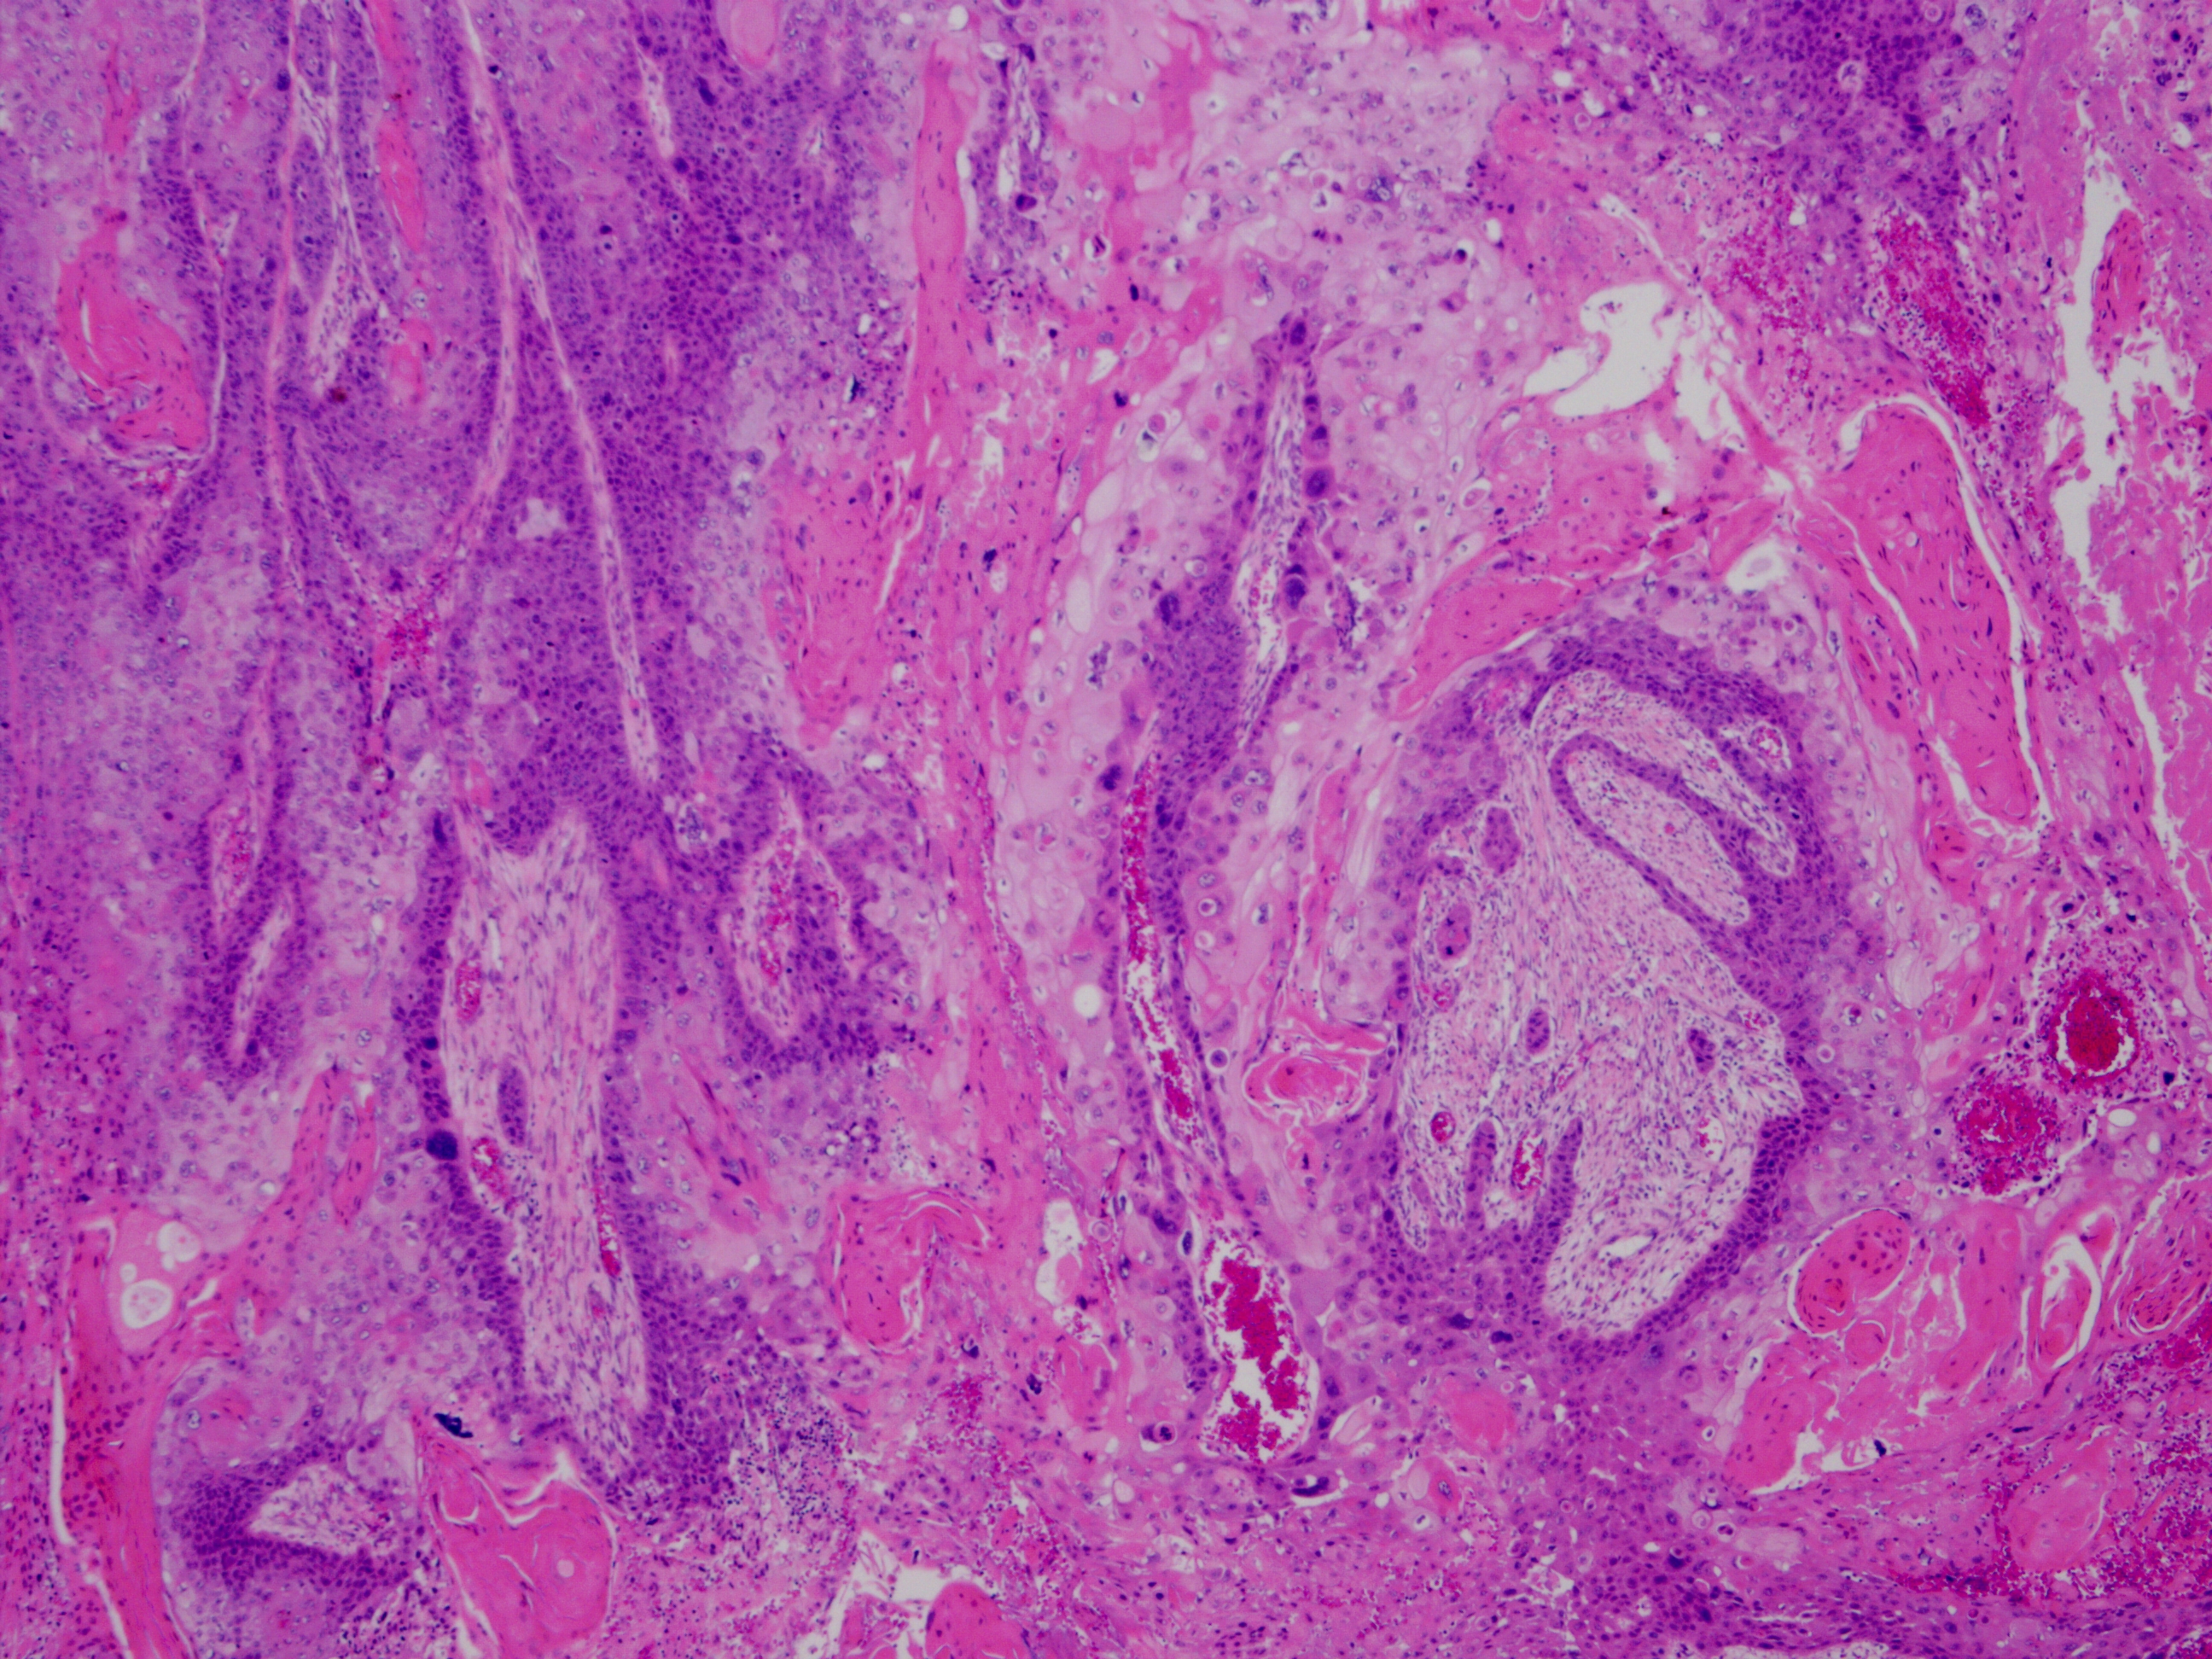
Above: 4× objective.
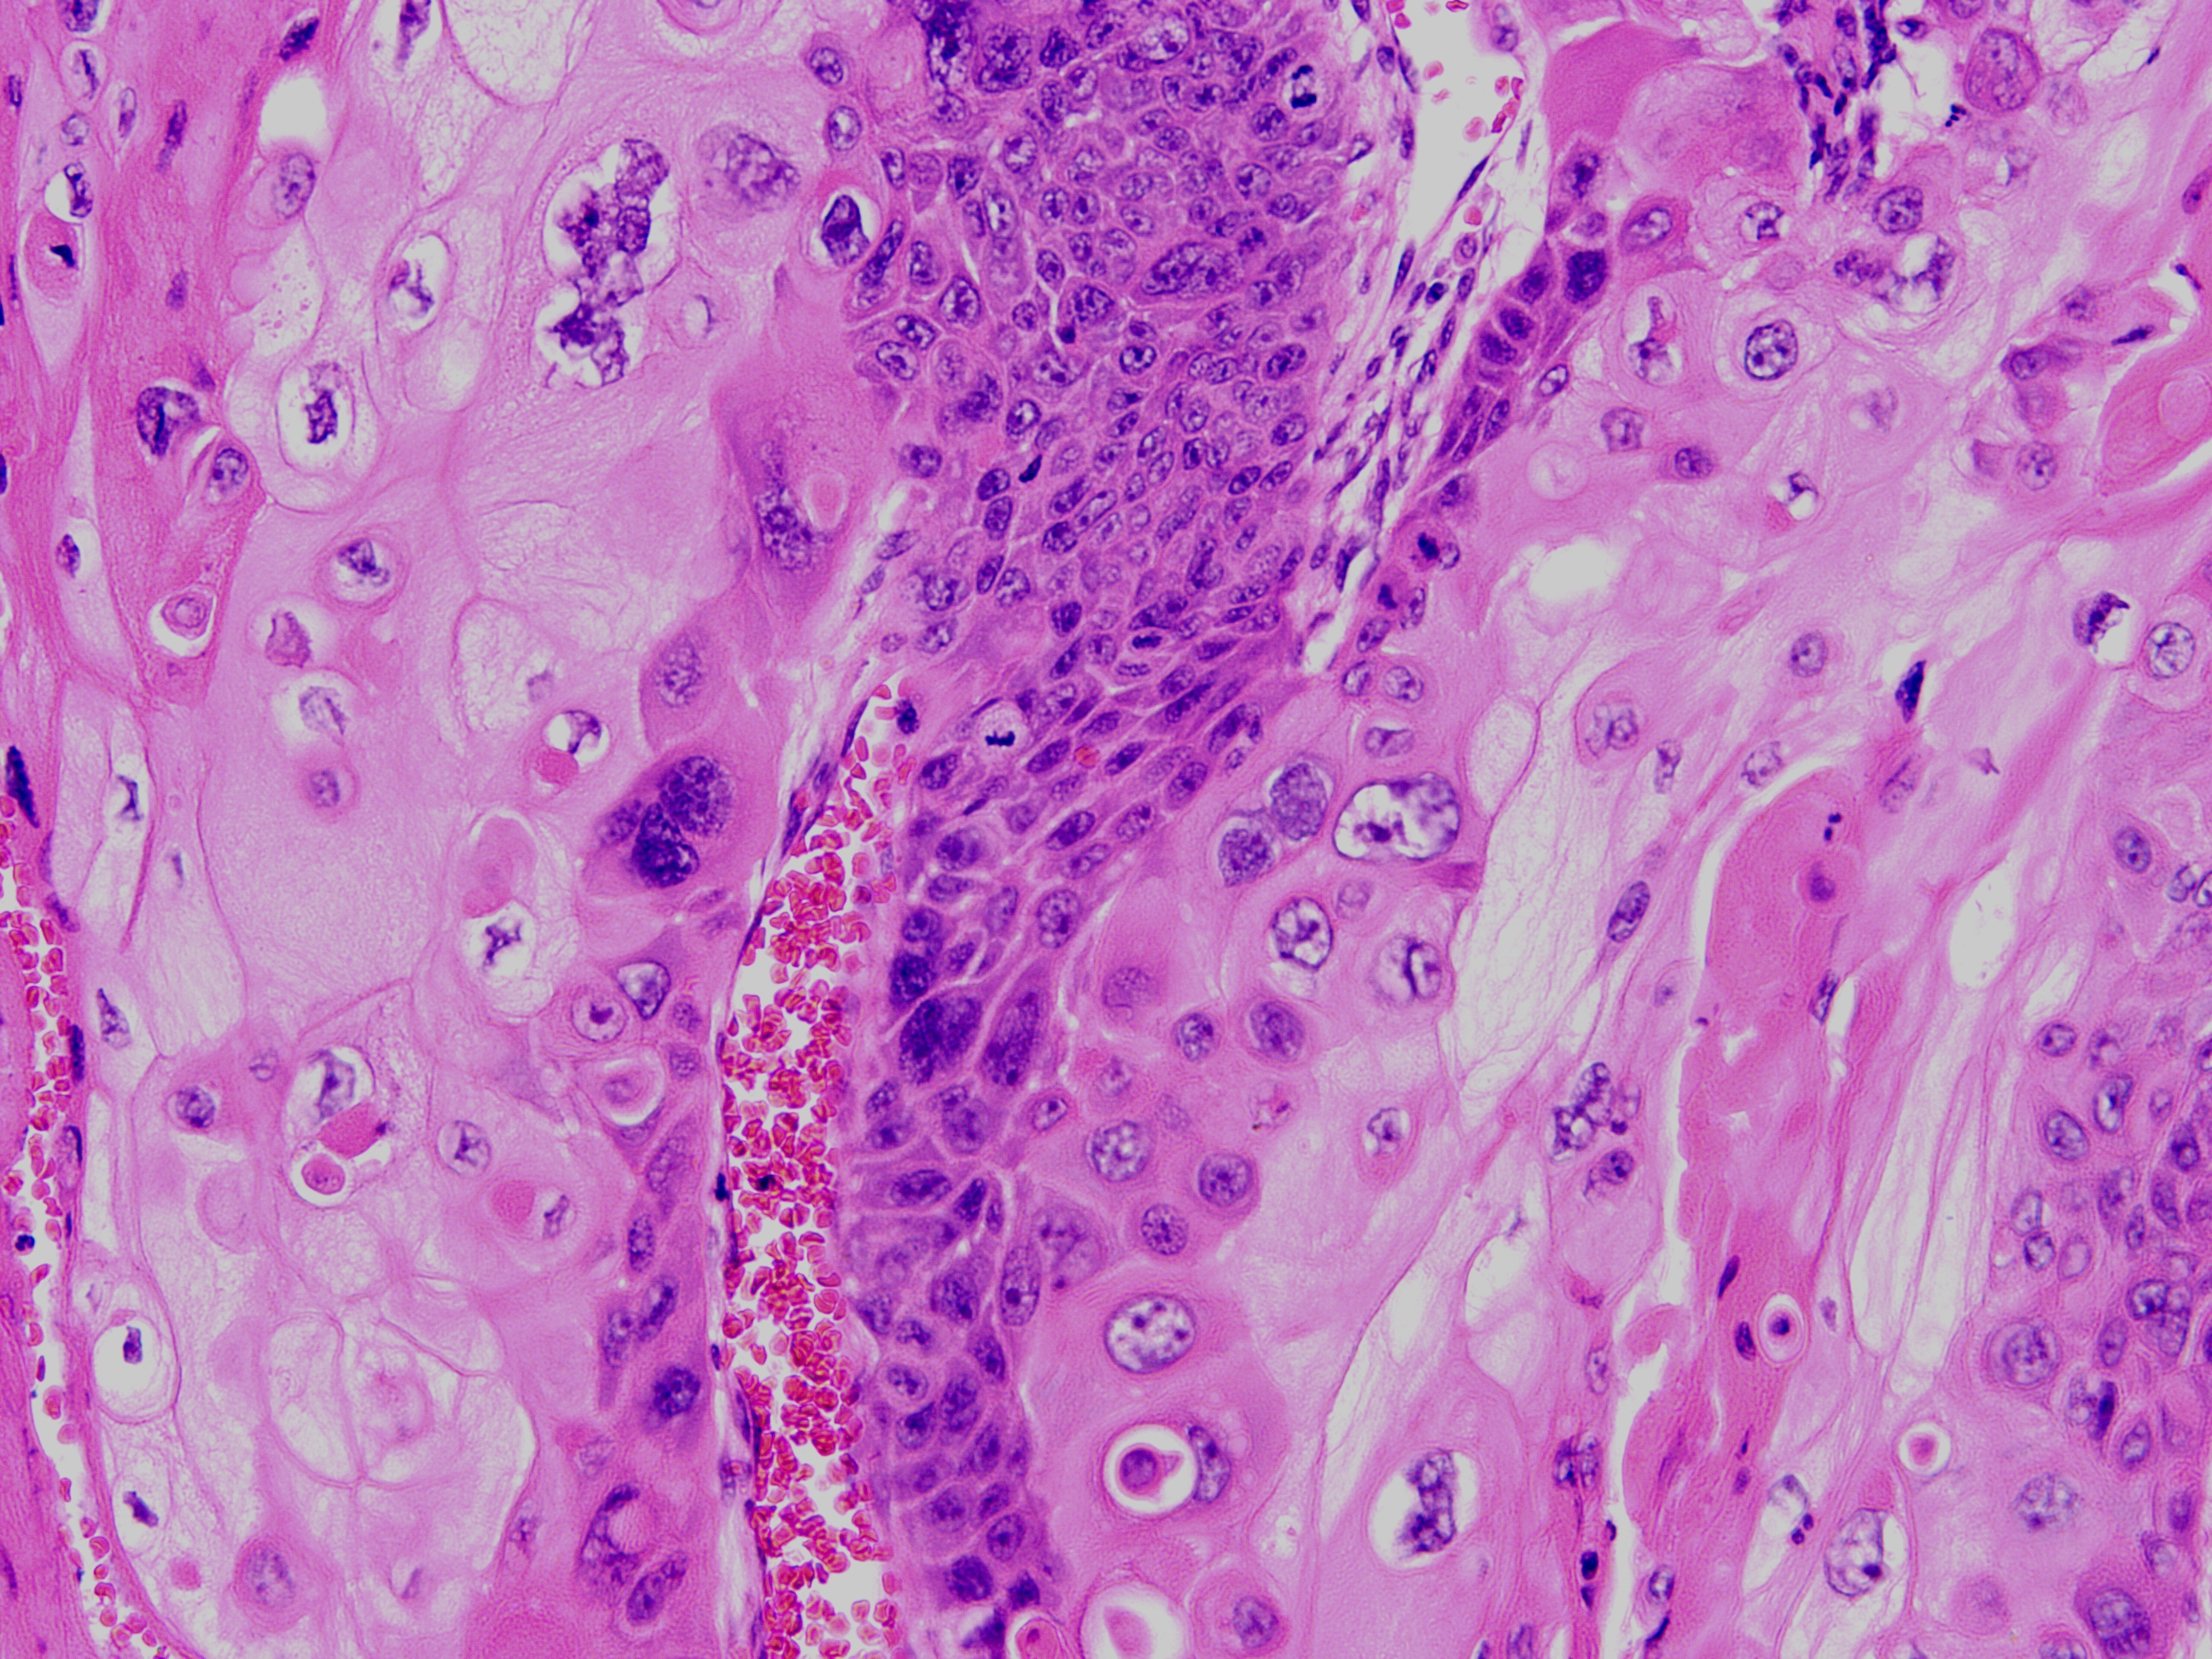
Above: 20× objective.
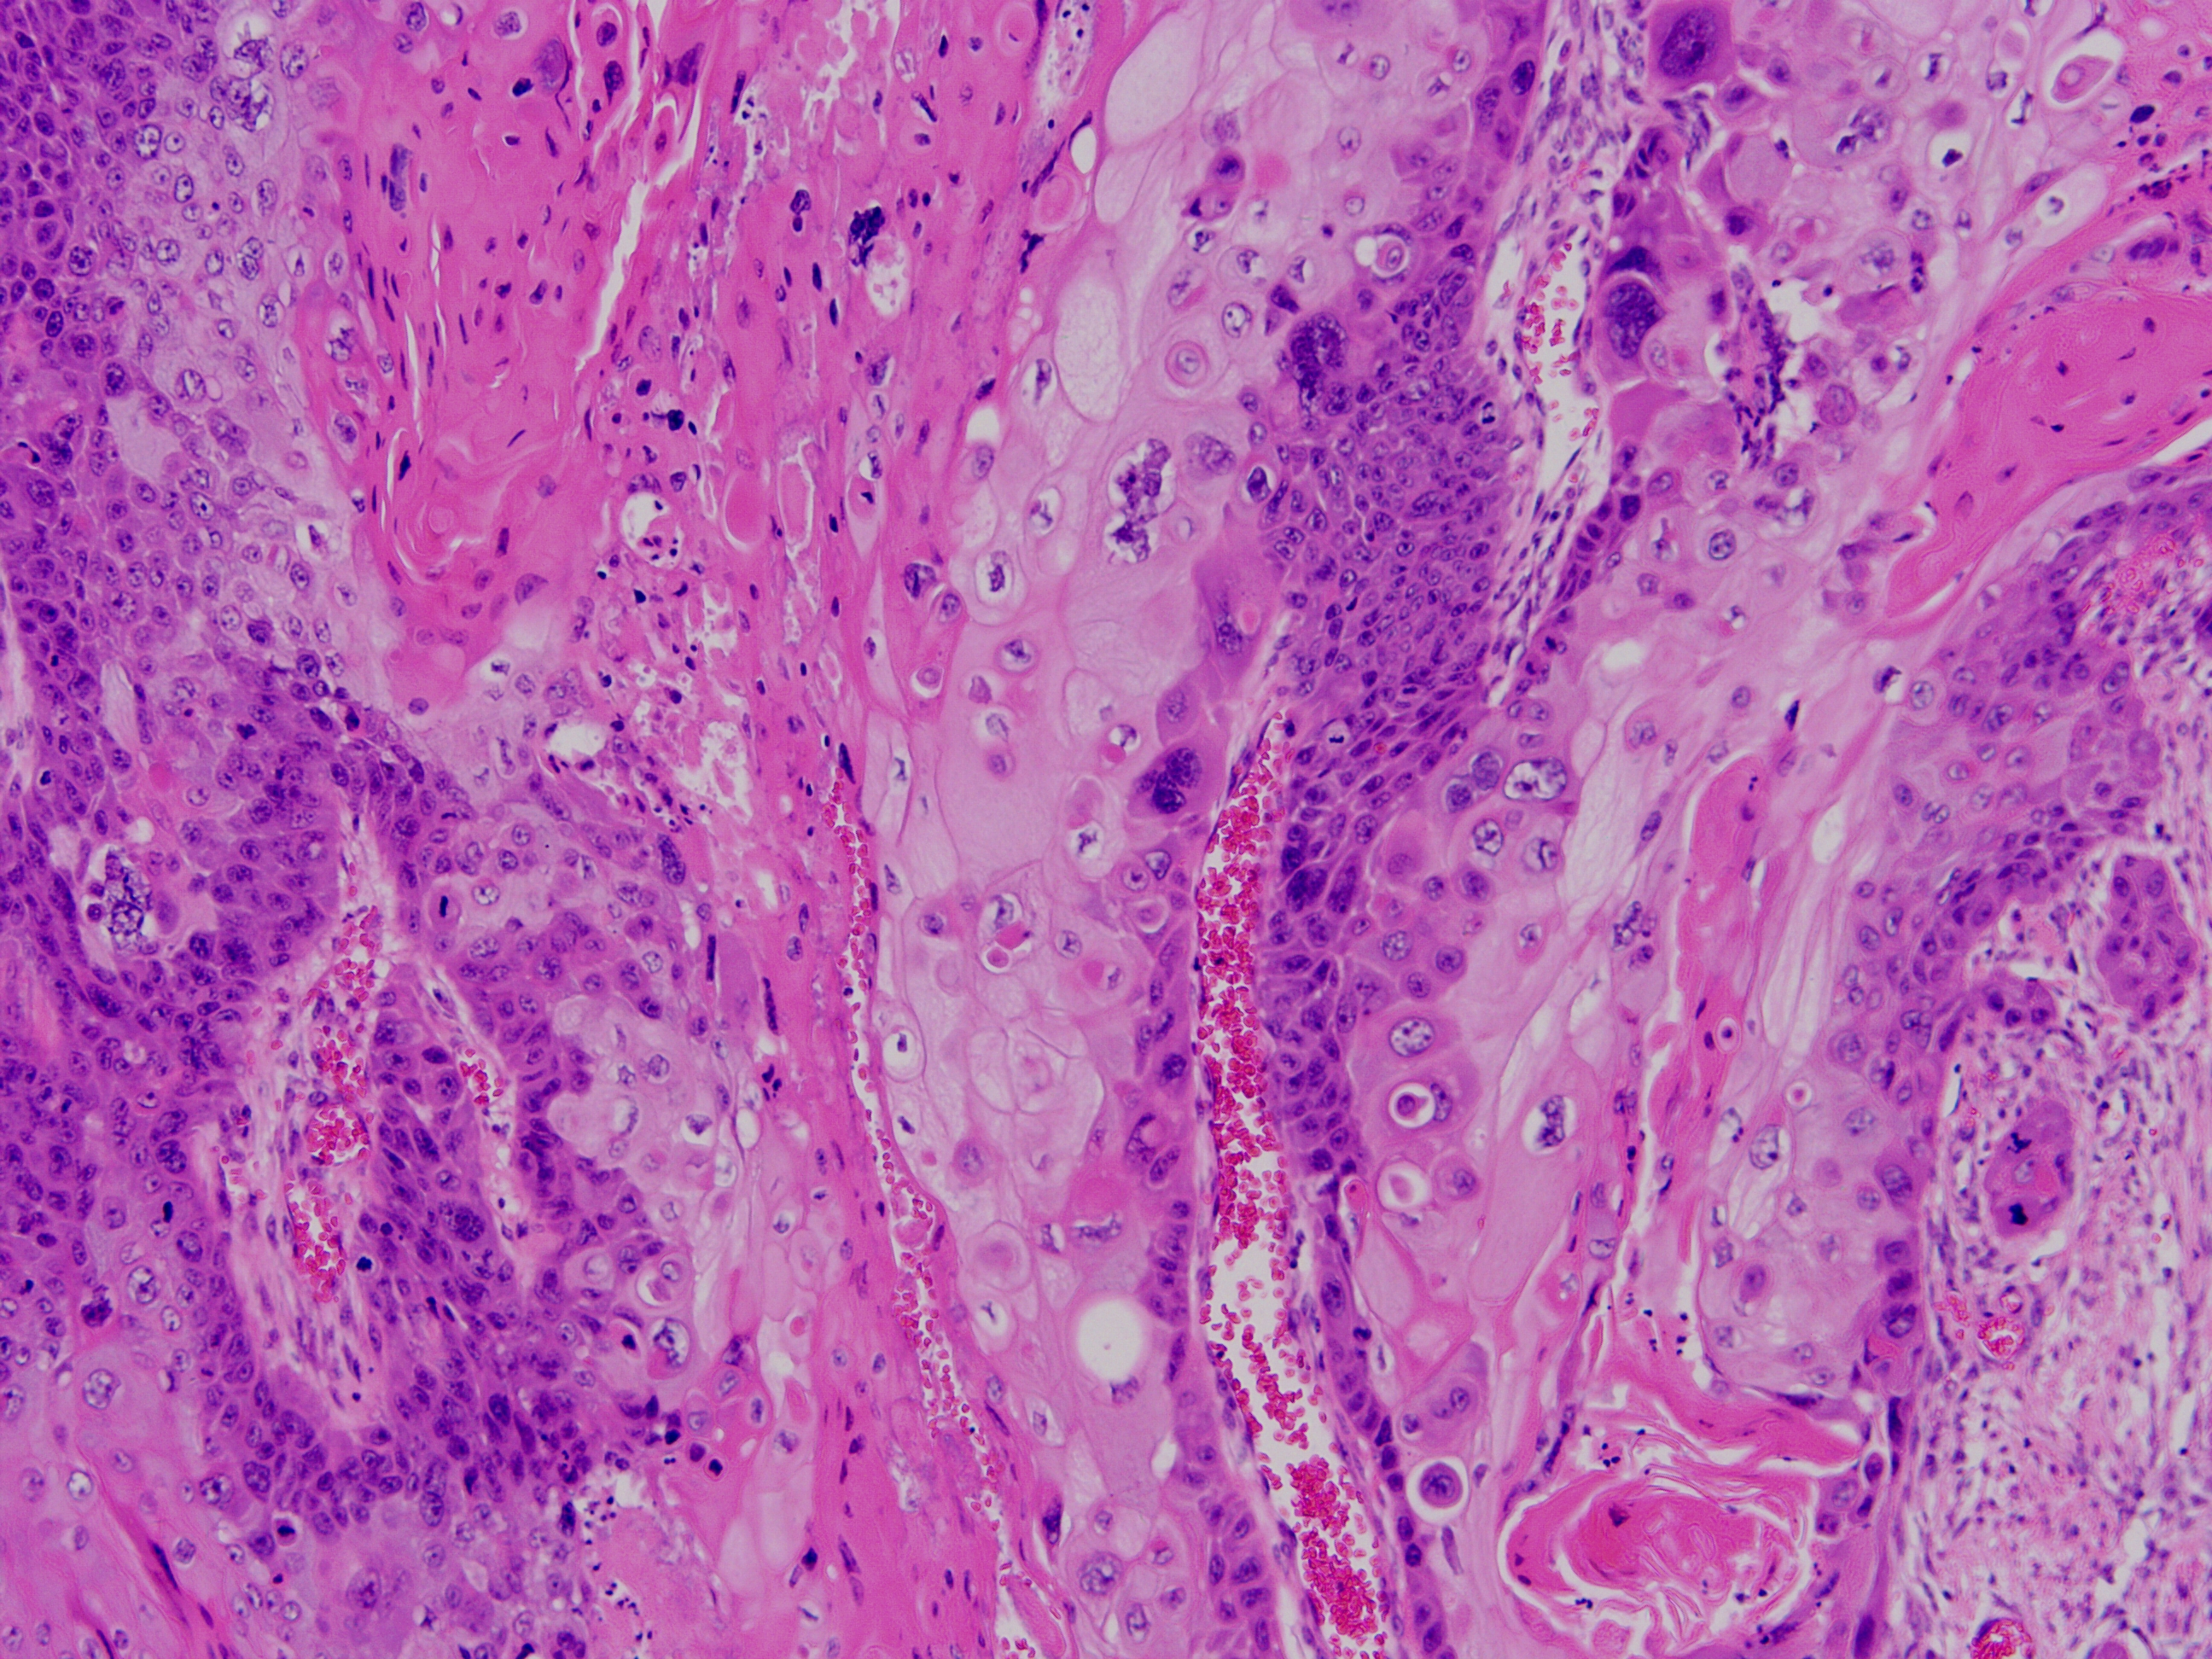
Above: 10× objective.
Paraffin section from the floor of the mouth, H&E: three views of one area from the central part of the tumor.
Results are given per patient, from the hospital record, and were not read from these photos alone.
Pathology gave a diagnosis of well differentiated squamous cell carcinoma (G1). There is no record of vascular invasion, perineural invasion (PNI) or metastasis to head and neck lymph nodes. The record gives the resection margin as clear of tumor.